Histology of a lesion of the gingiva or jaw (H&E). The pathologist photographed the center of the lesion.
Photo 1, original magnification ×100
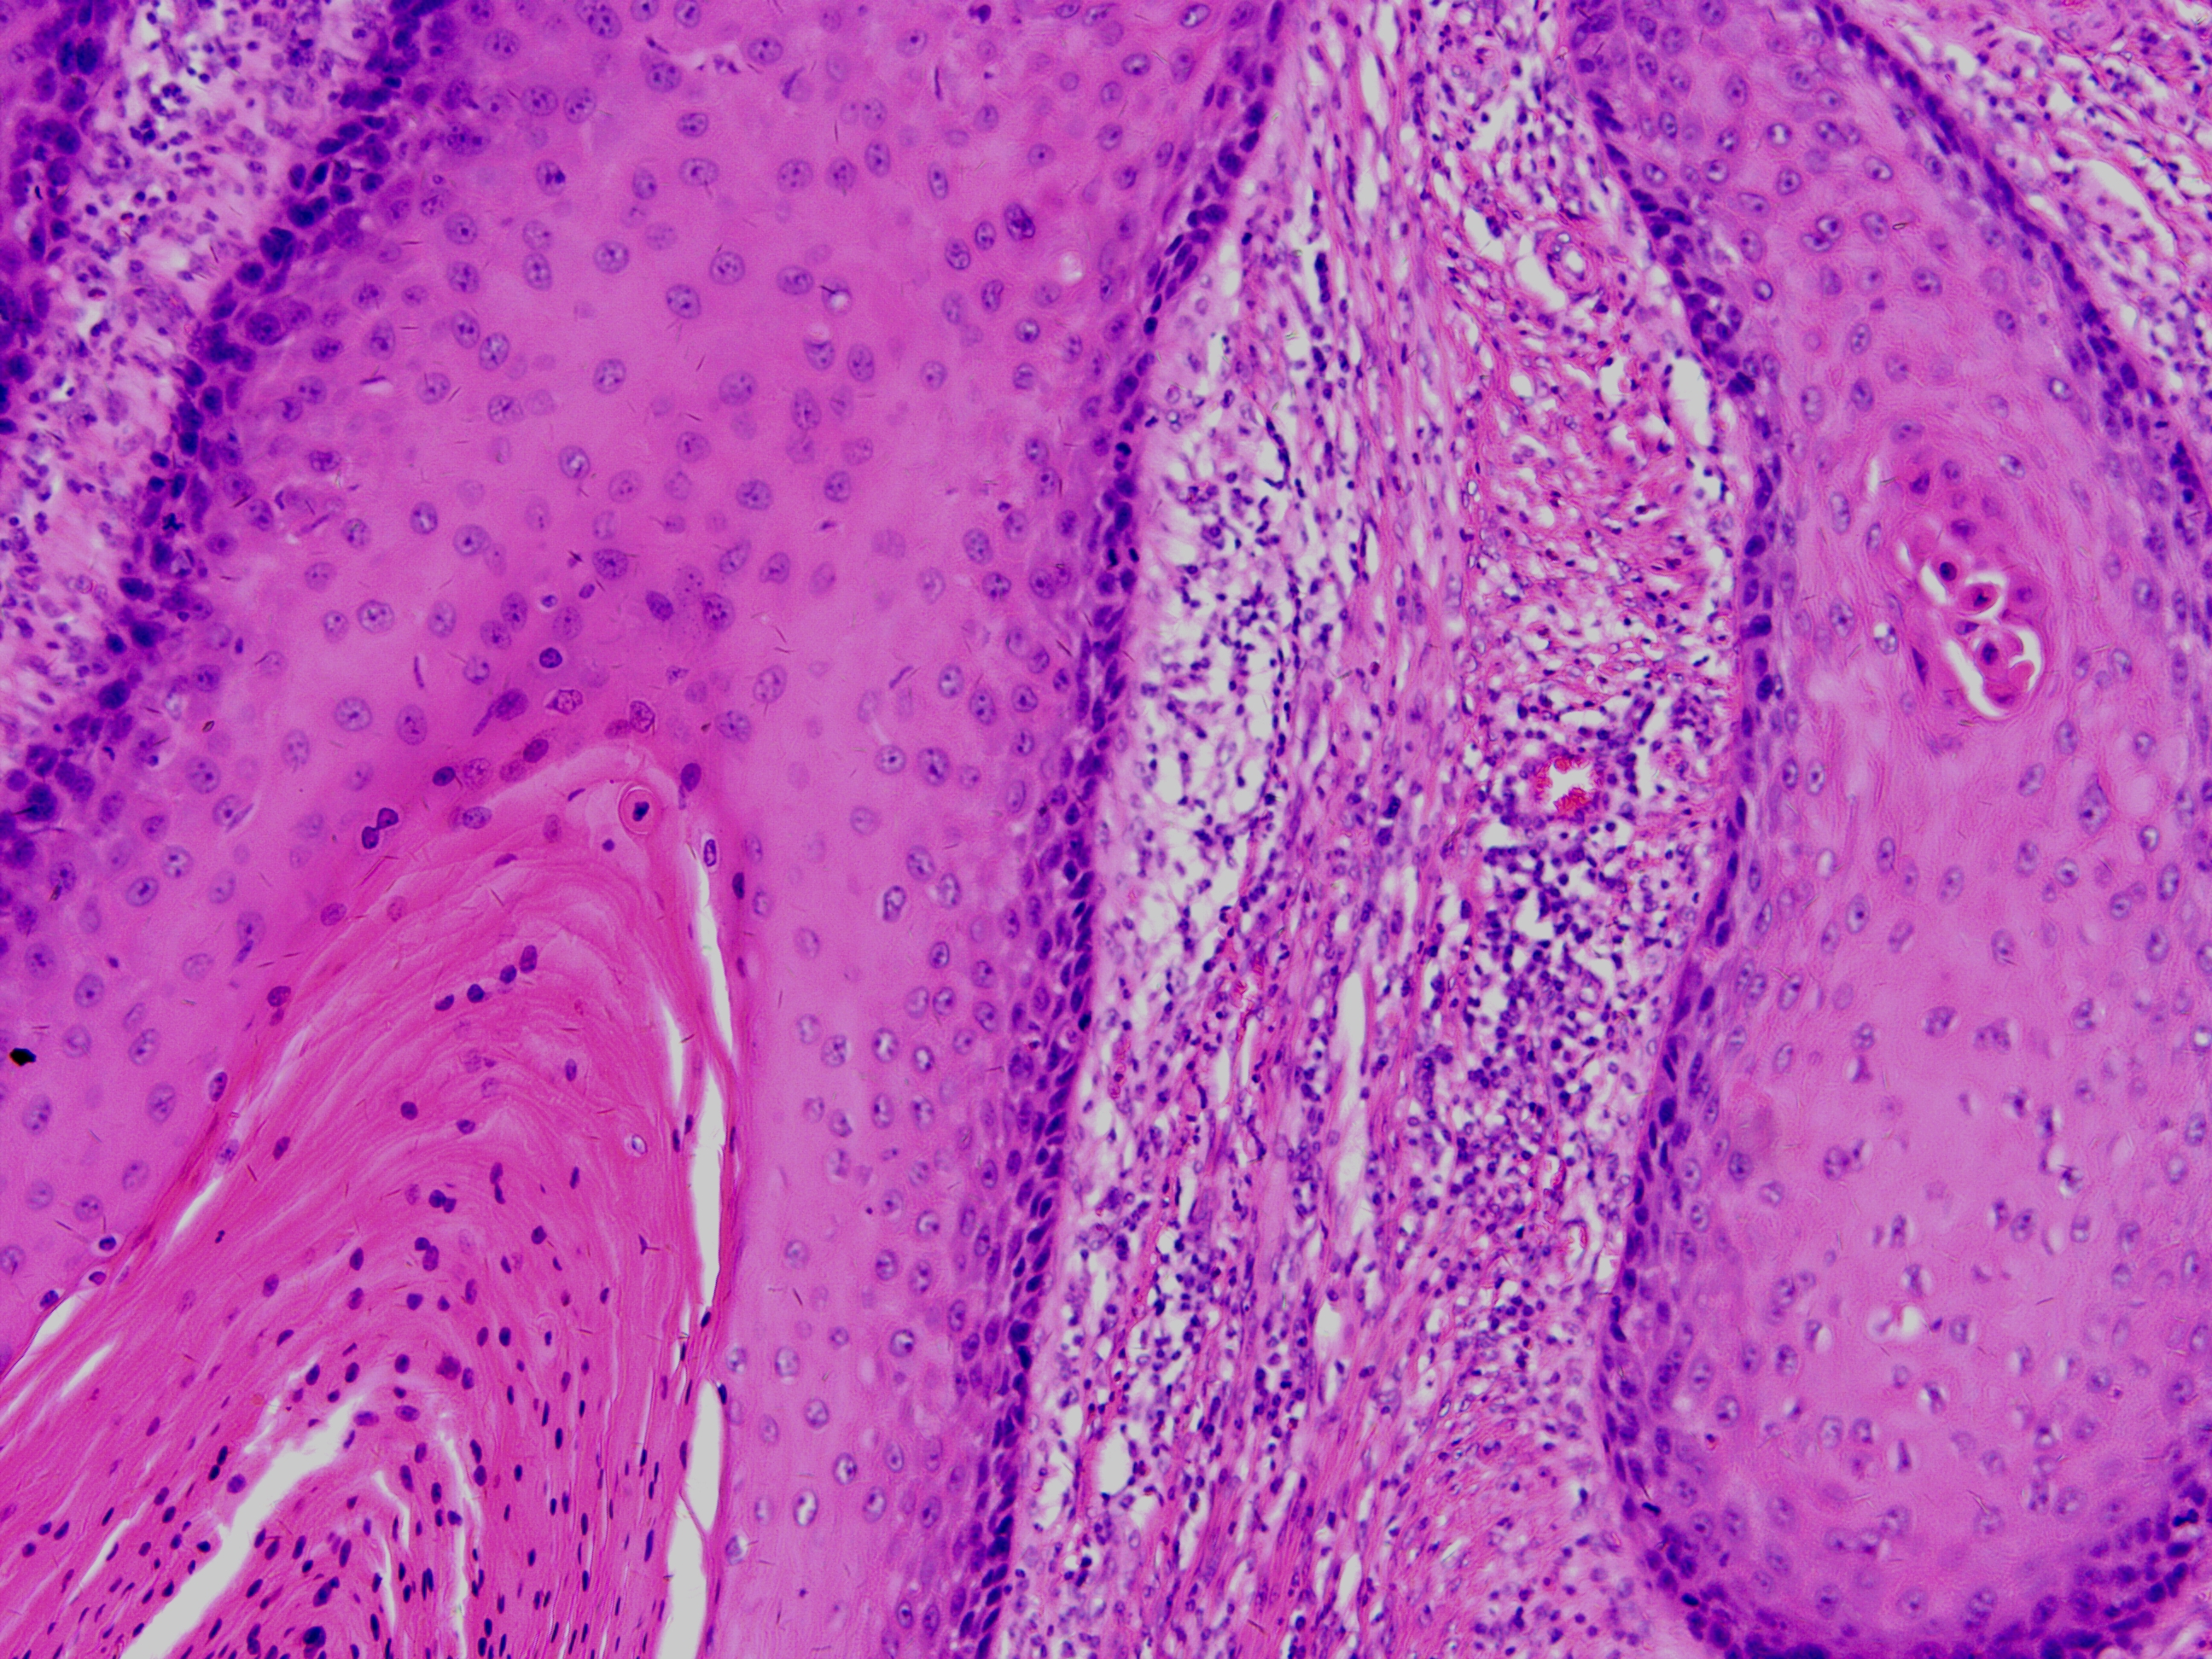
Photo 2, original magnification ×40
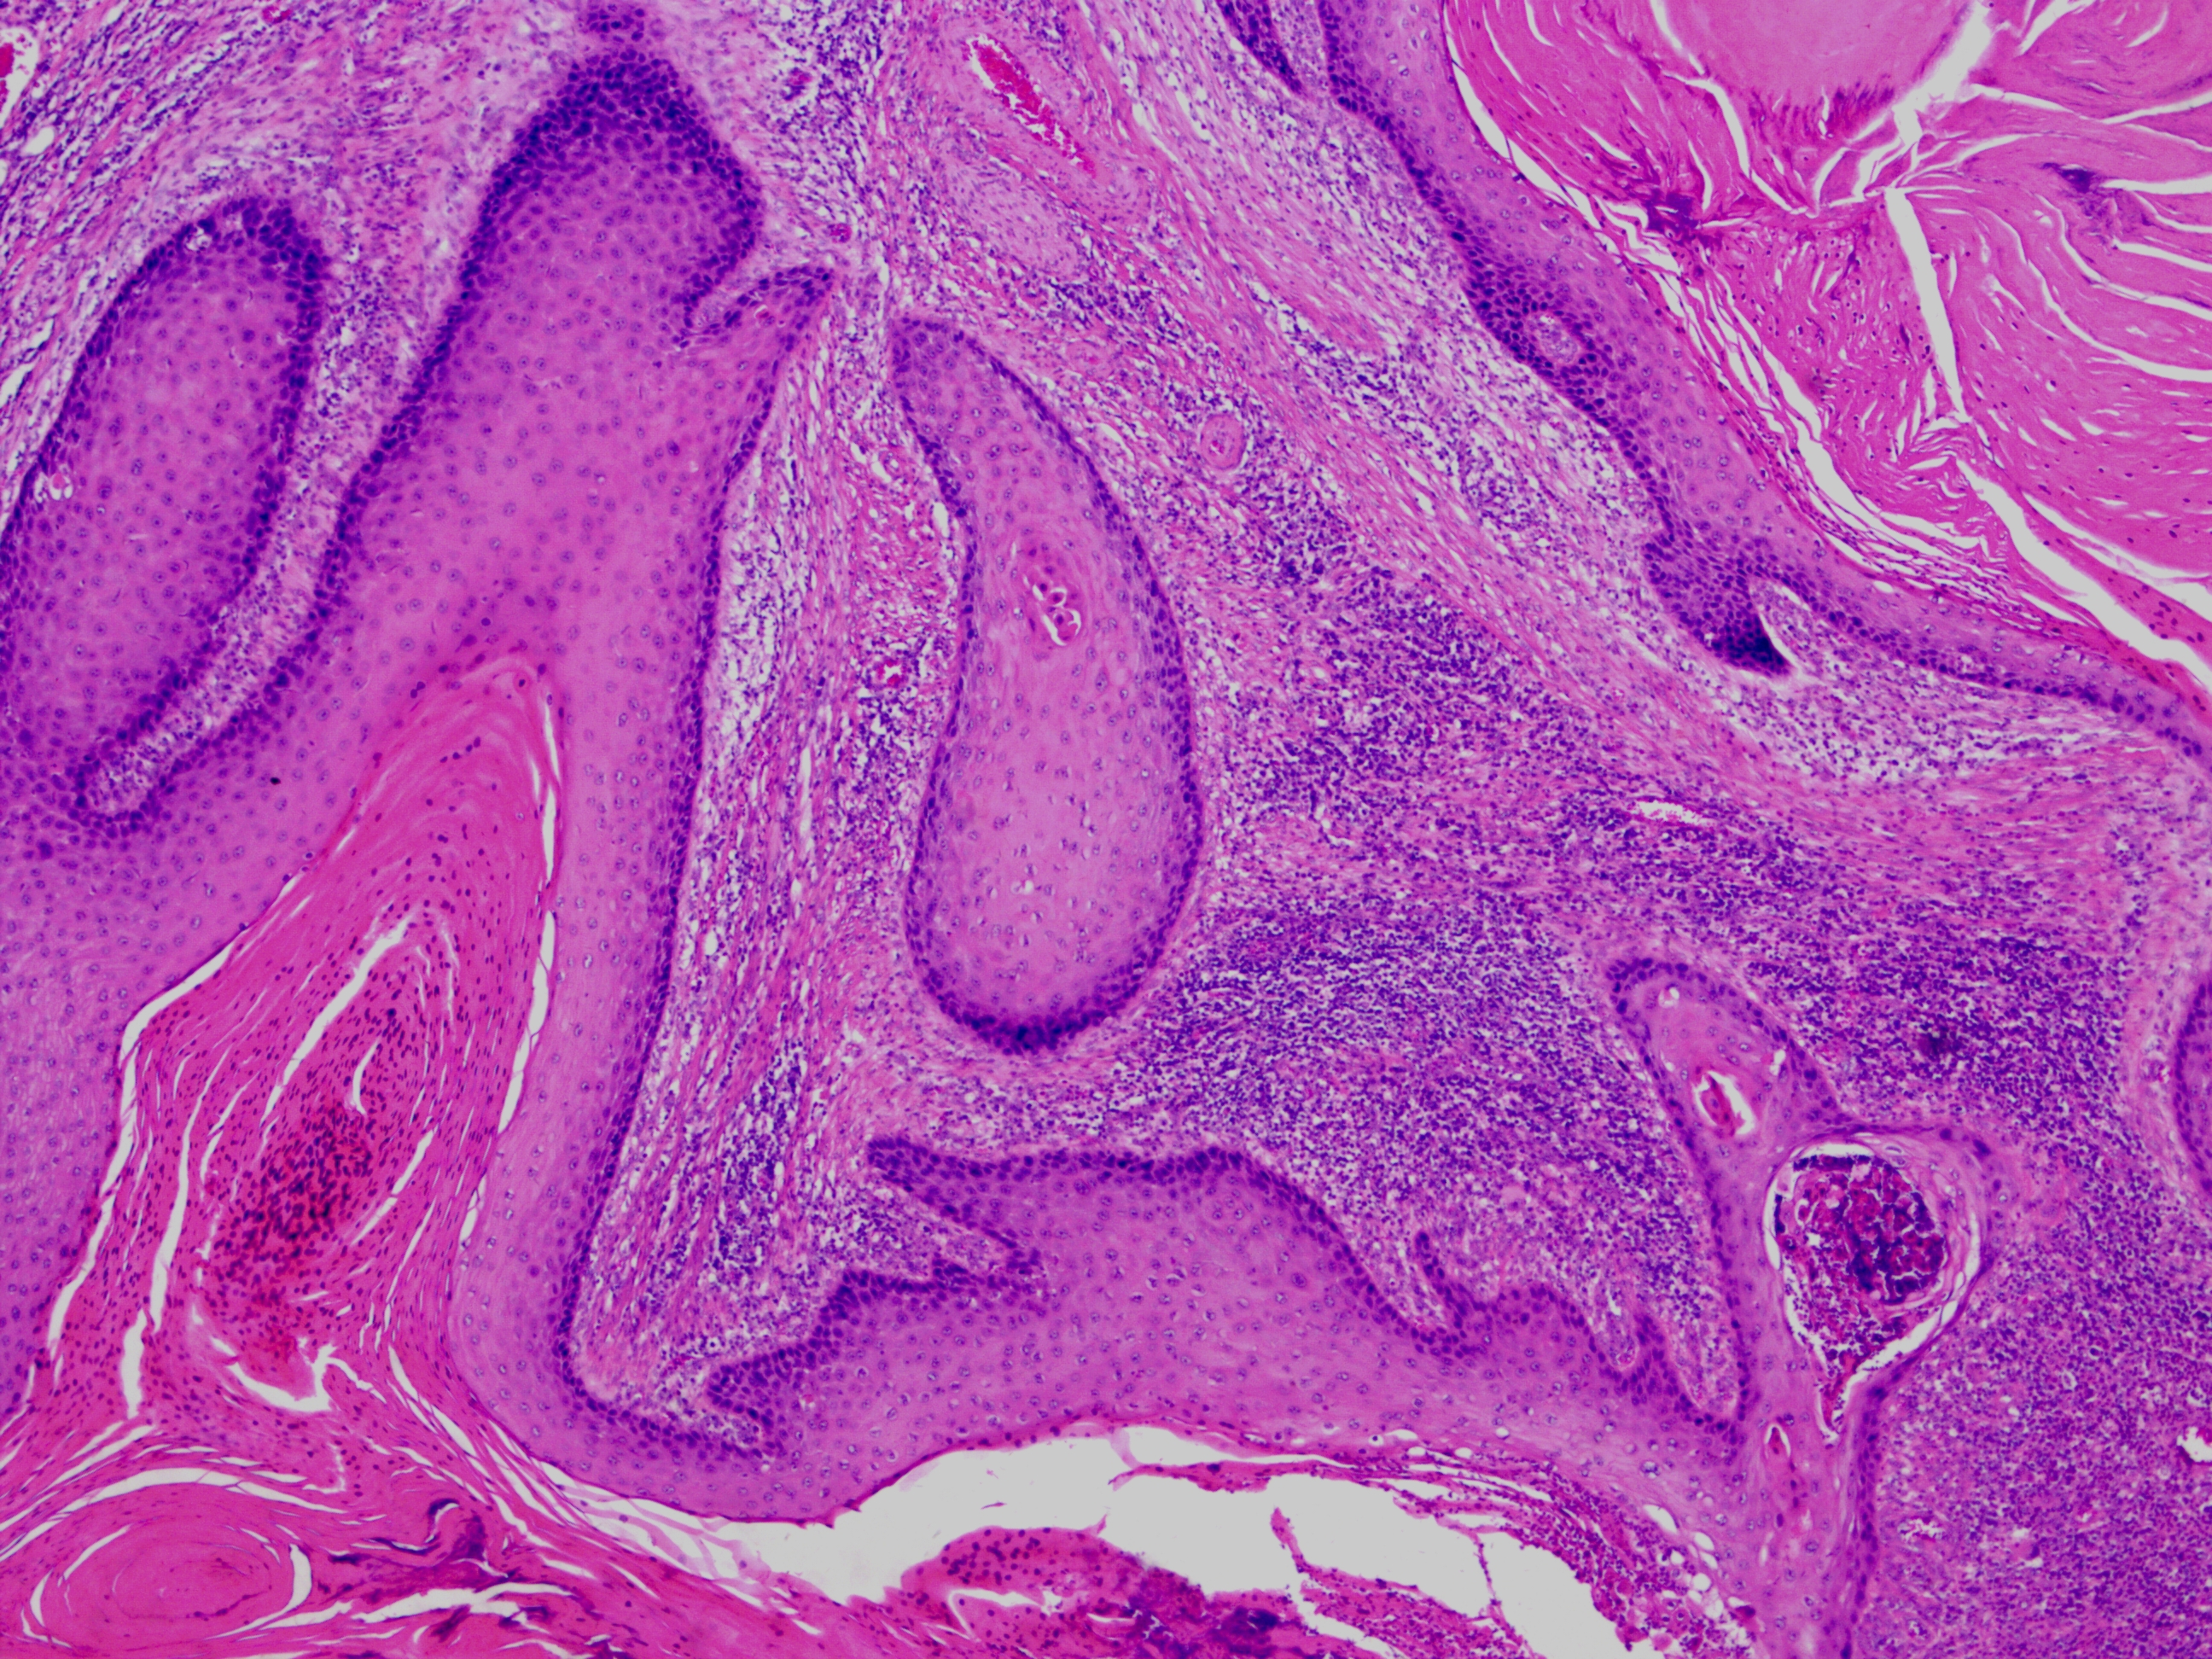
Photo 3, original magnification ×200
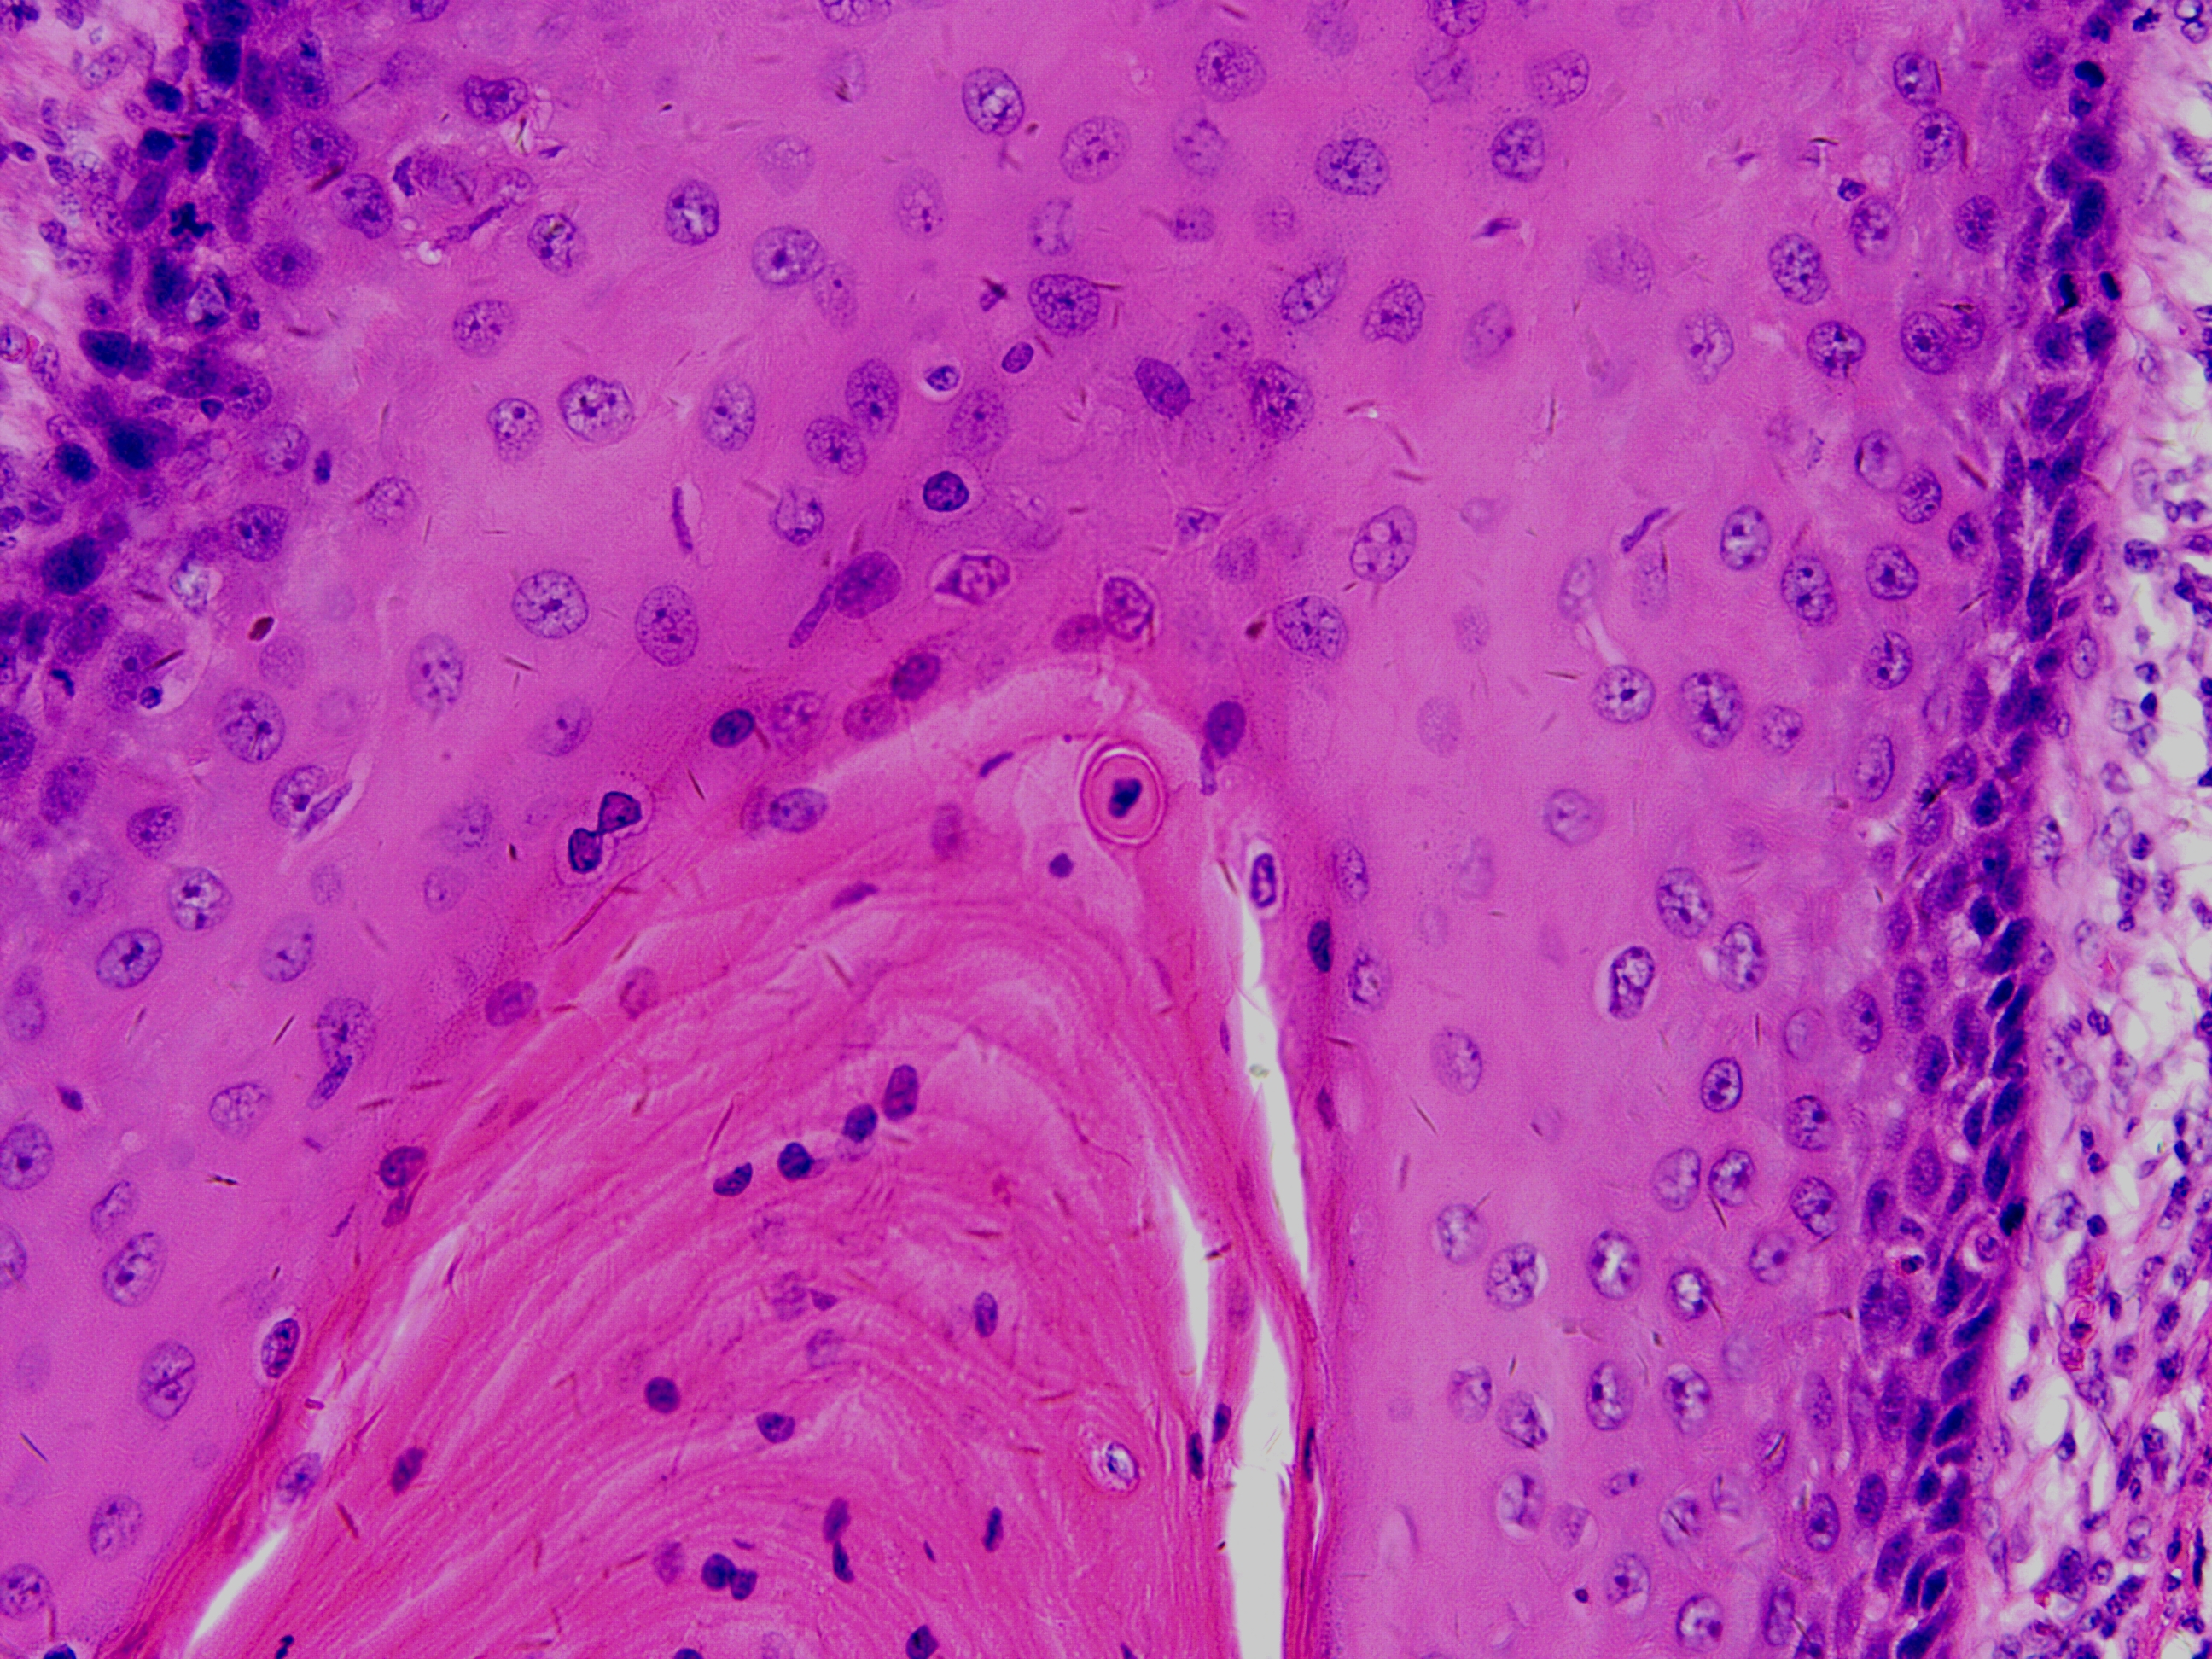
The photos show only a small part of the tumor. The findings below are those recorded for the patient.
The recorded diagnosis is oral squamous cell carcinoma, well differentiated. The patient's record lists lymph node metastasis. There is no record of vascular invasion or perineural invasion. The surgical margin was negative.